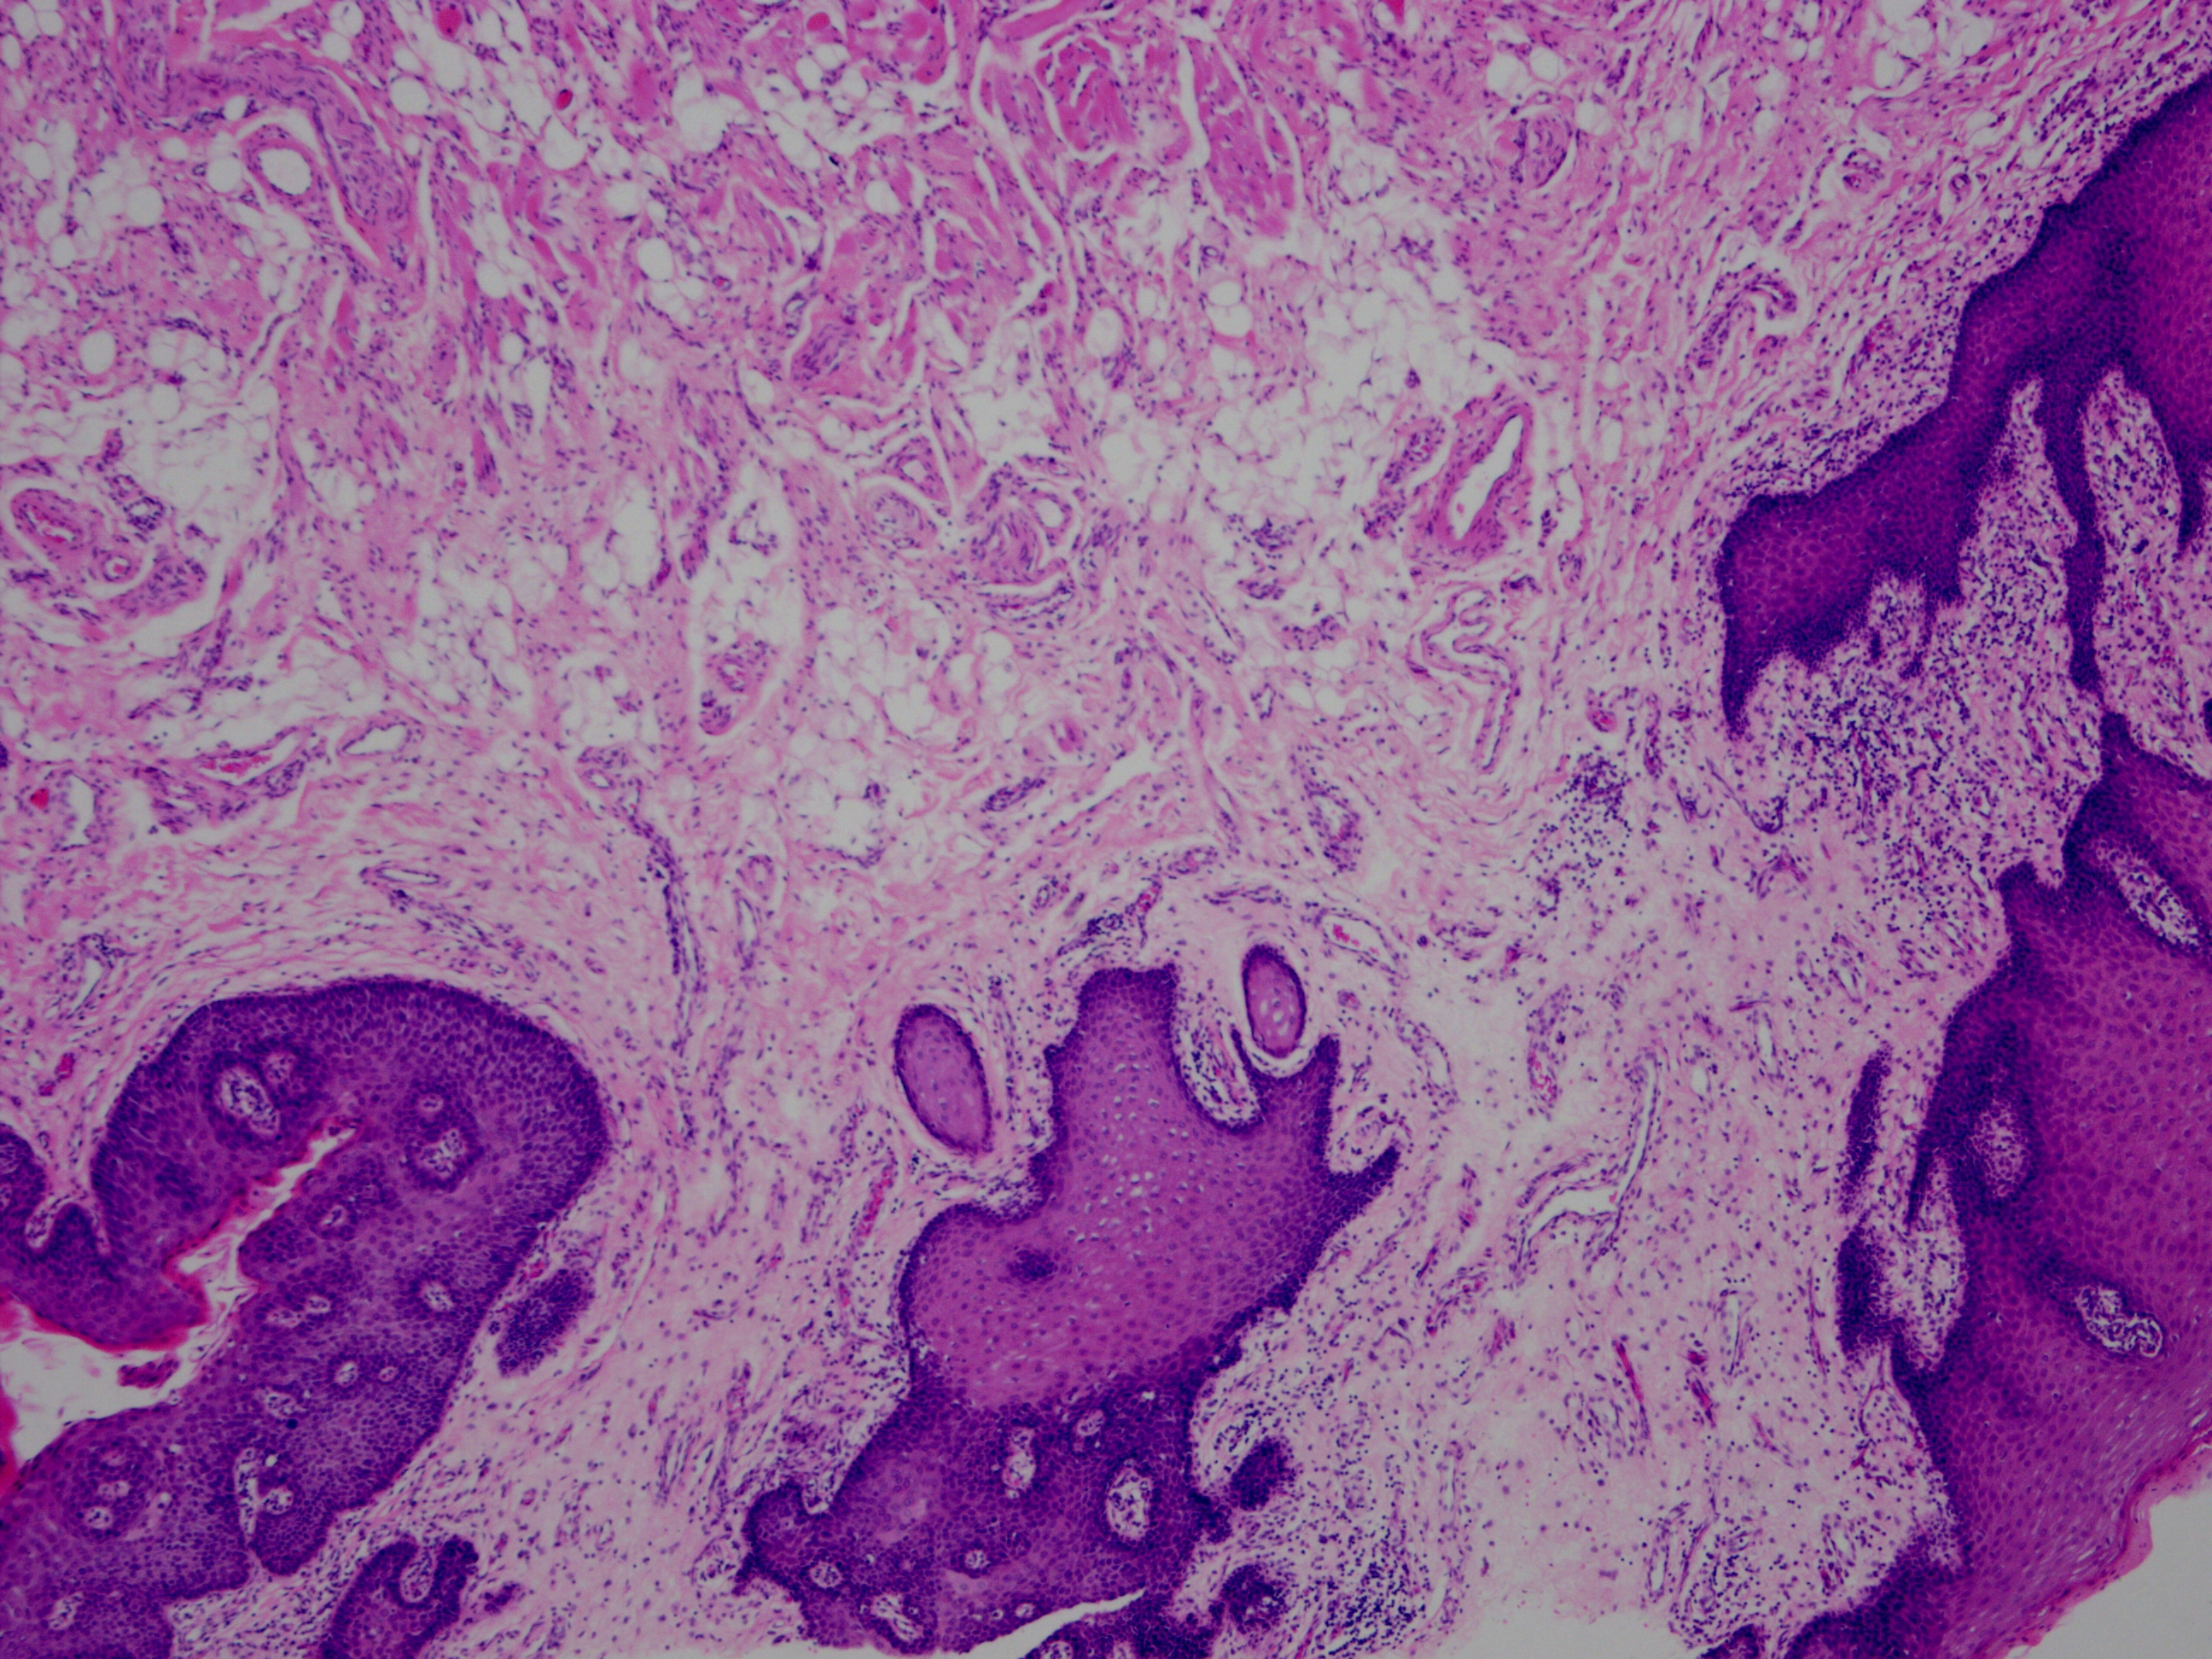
View 1: total magnification 40×.
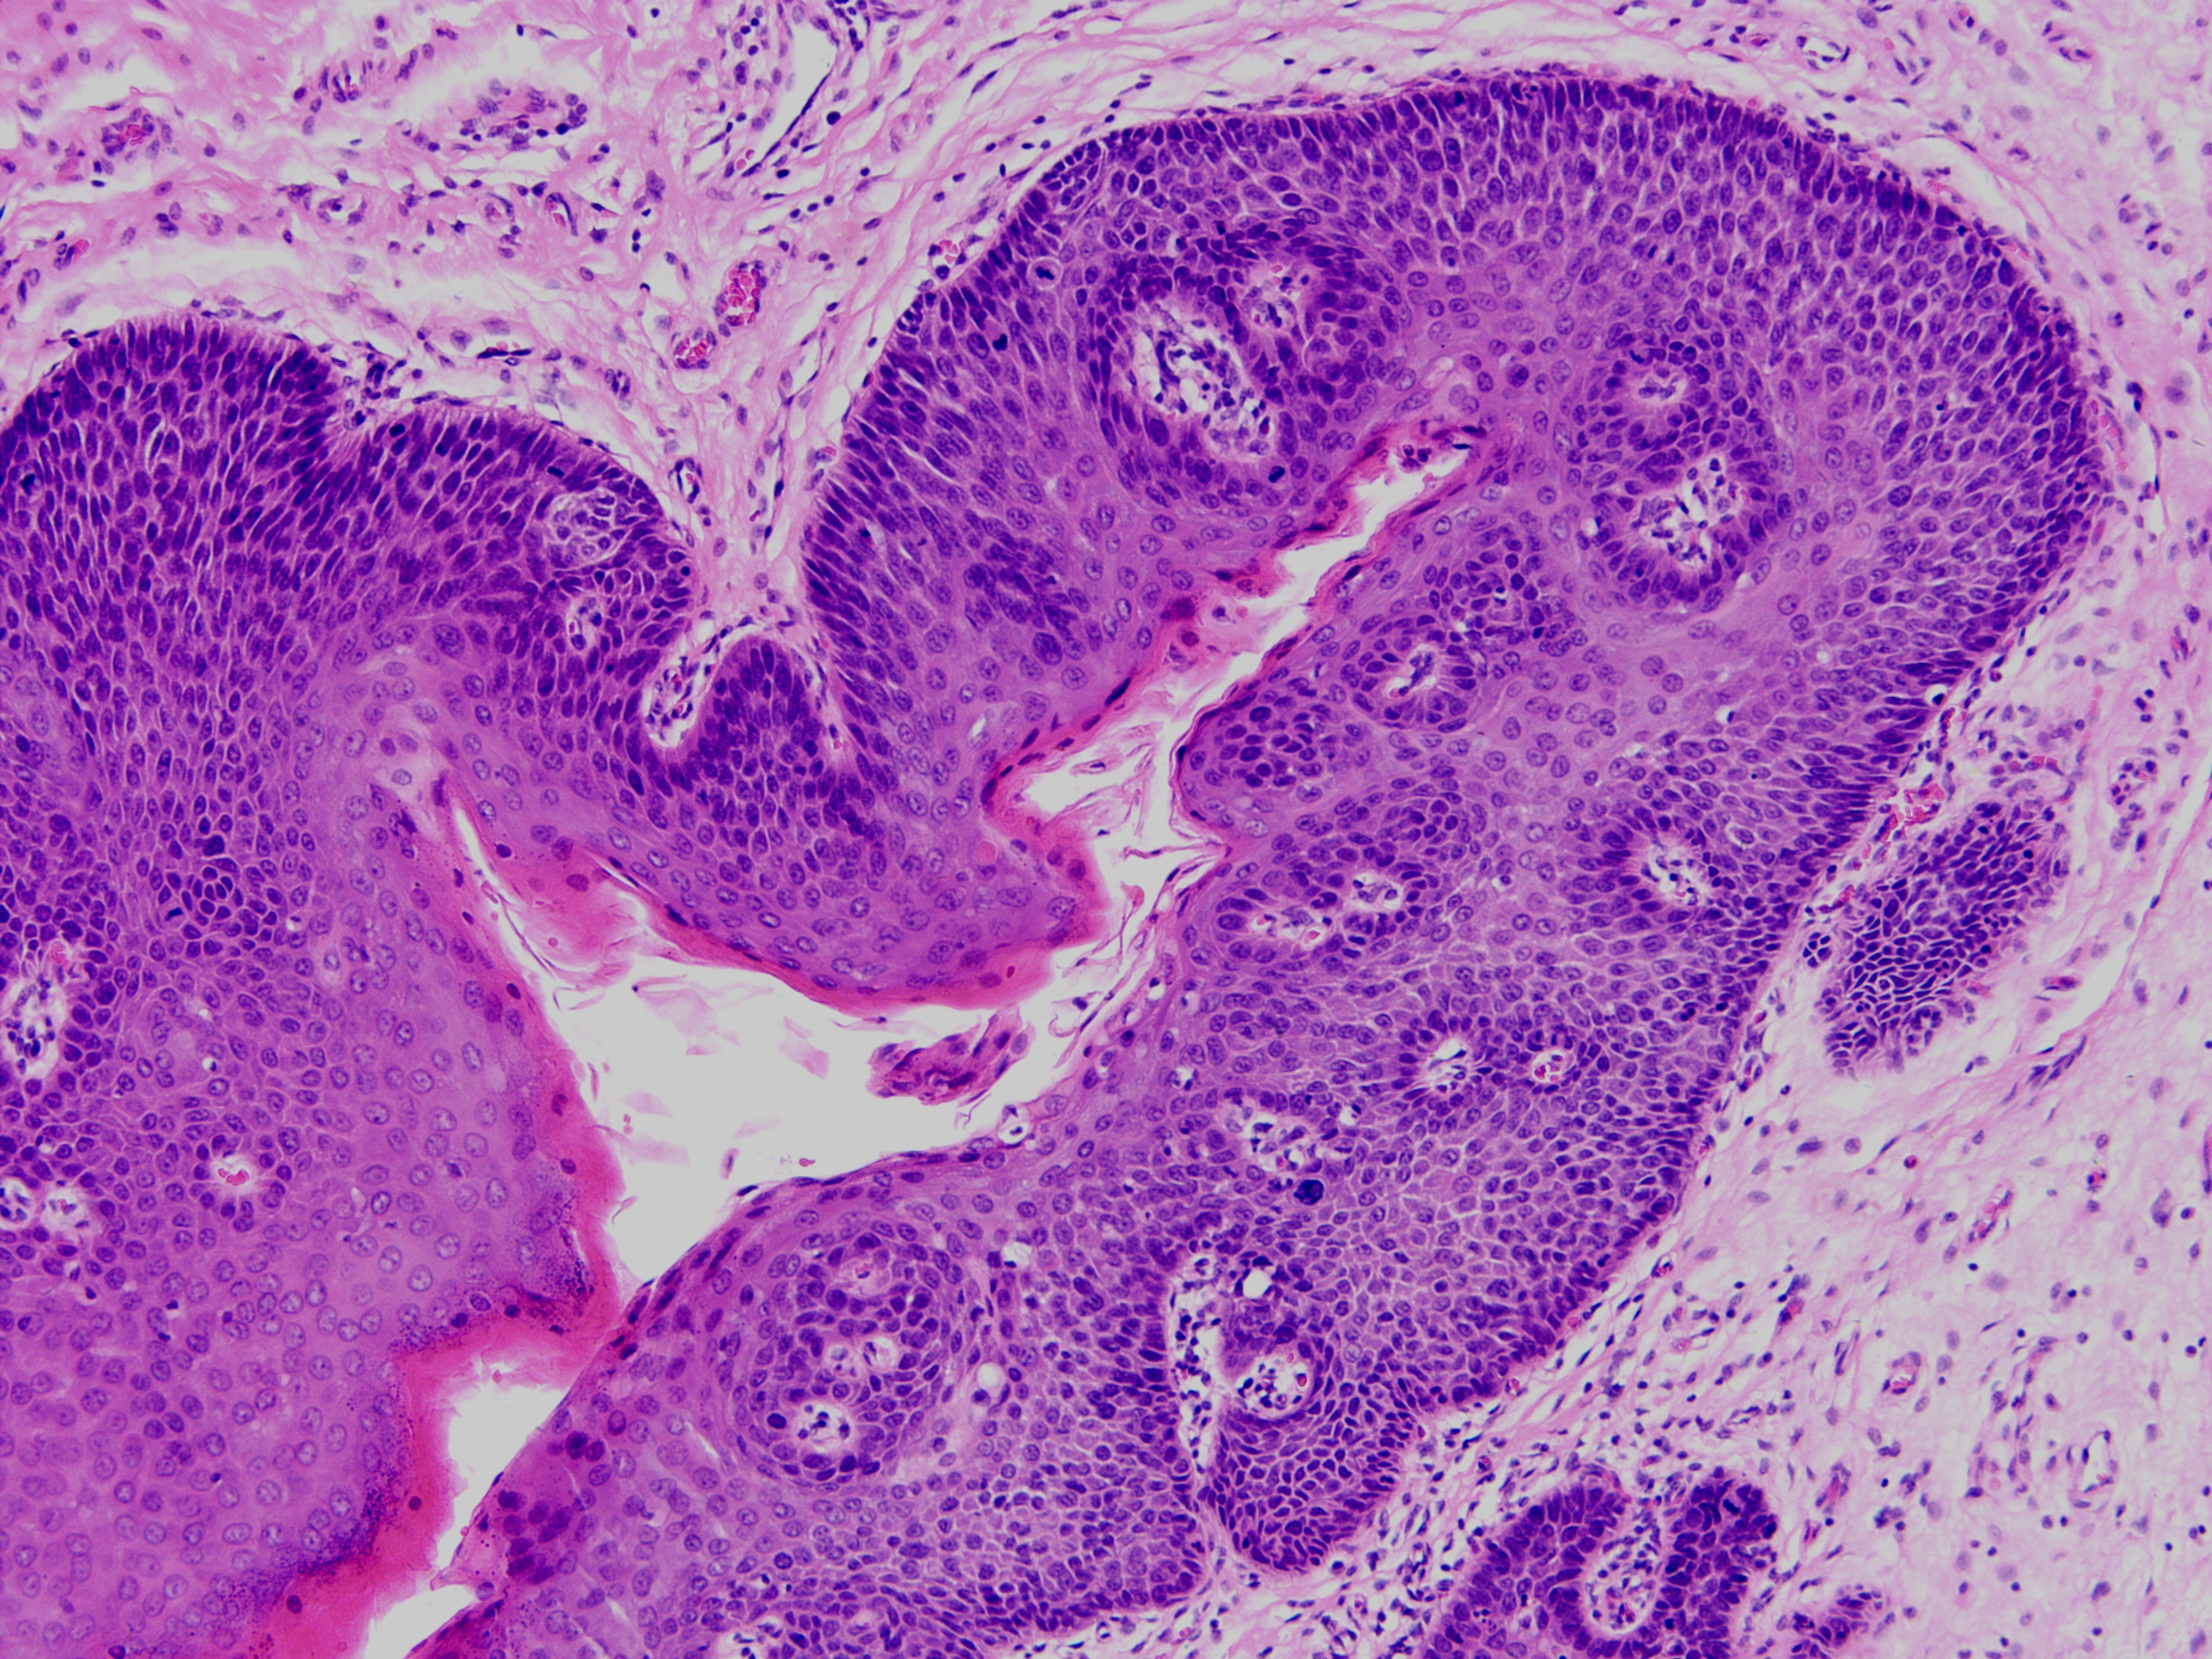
View 2: total magnification 100×.
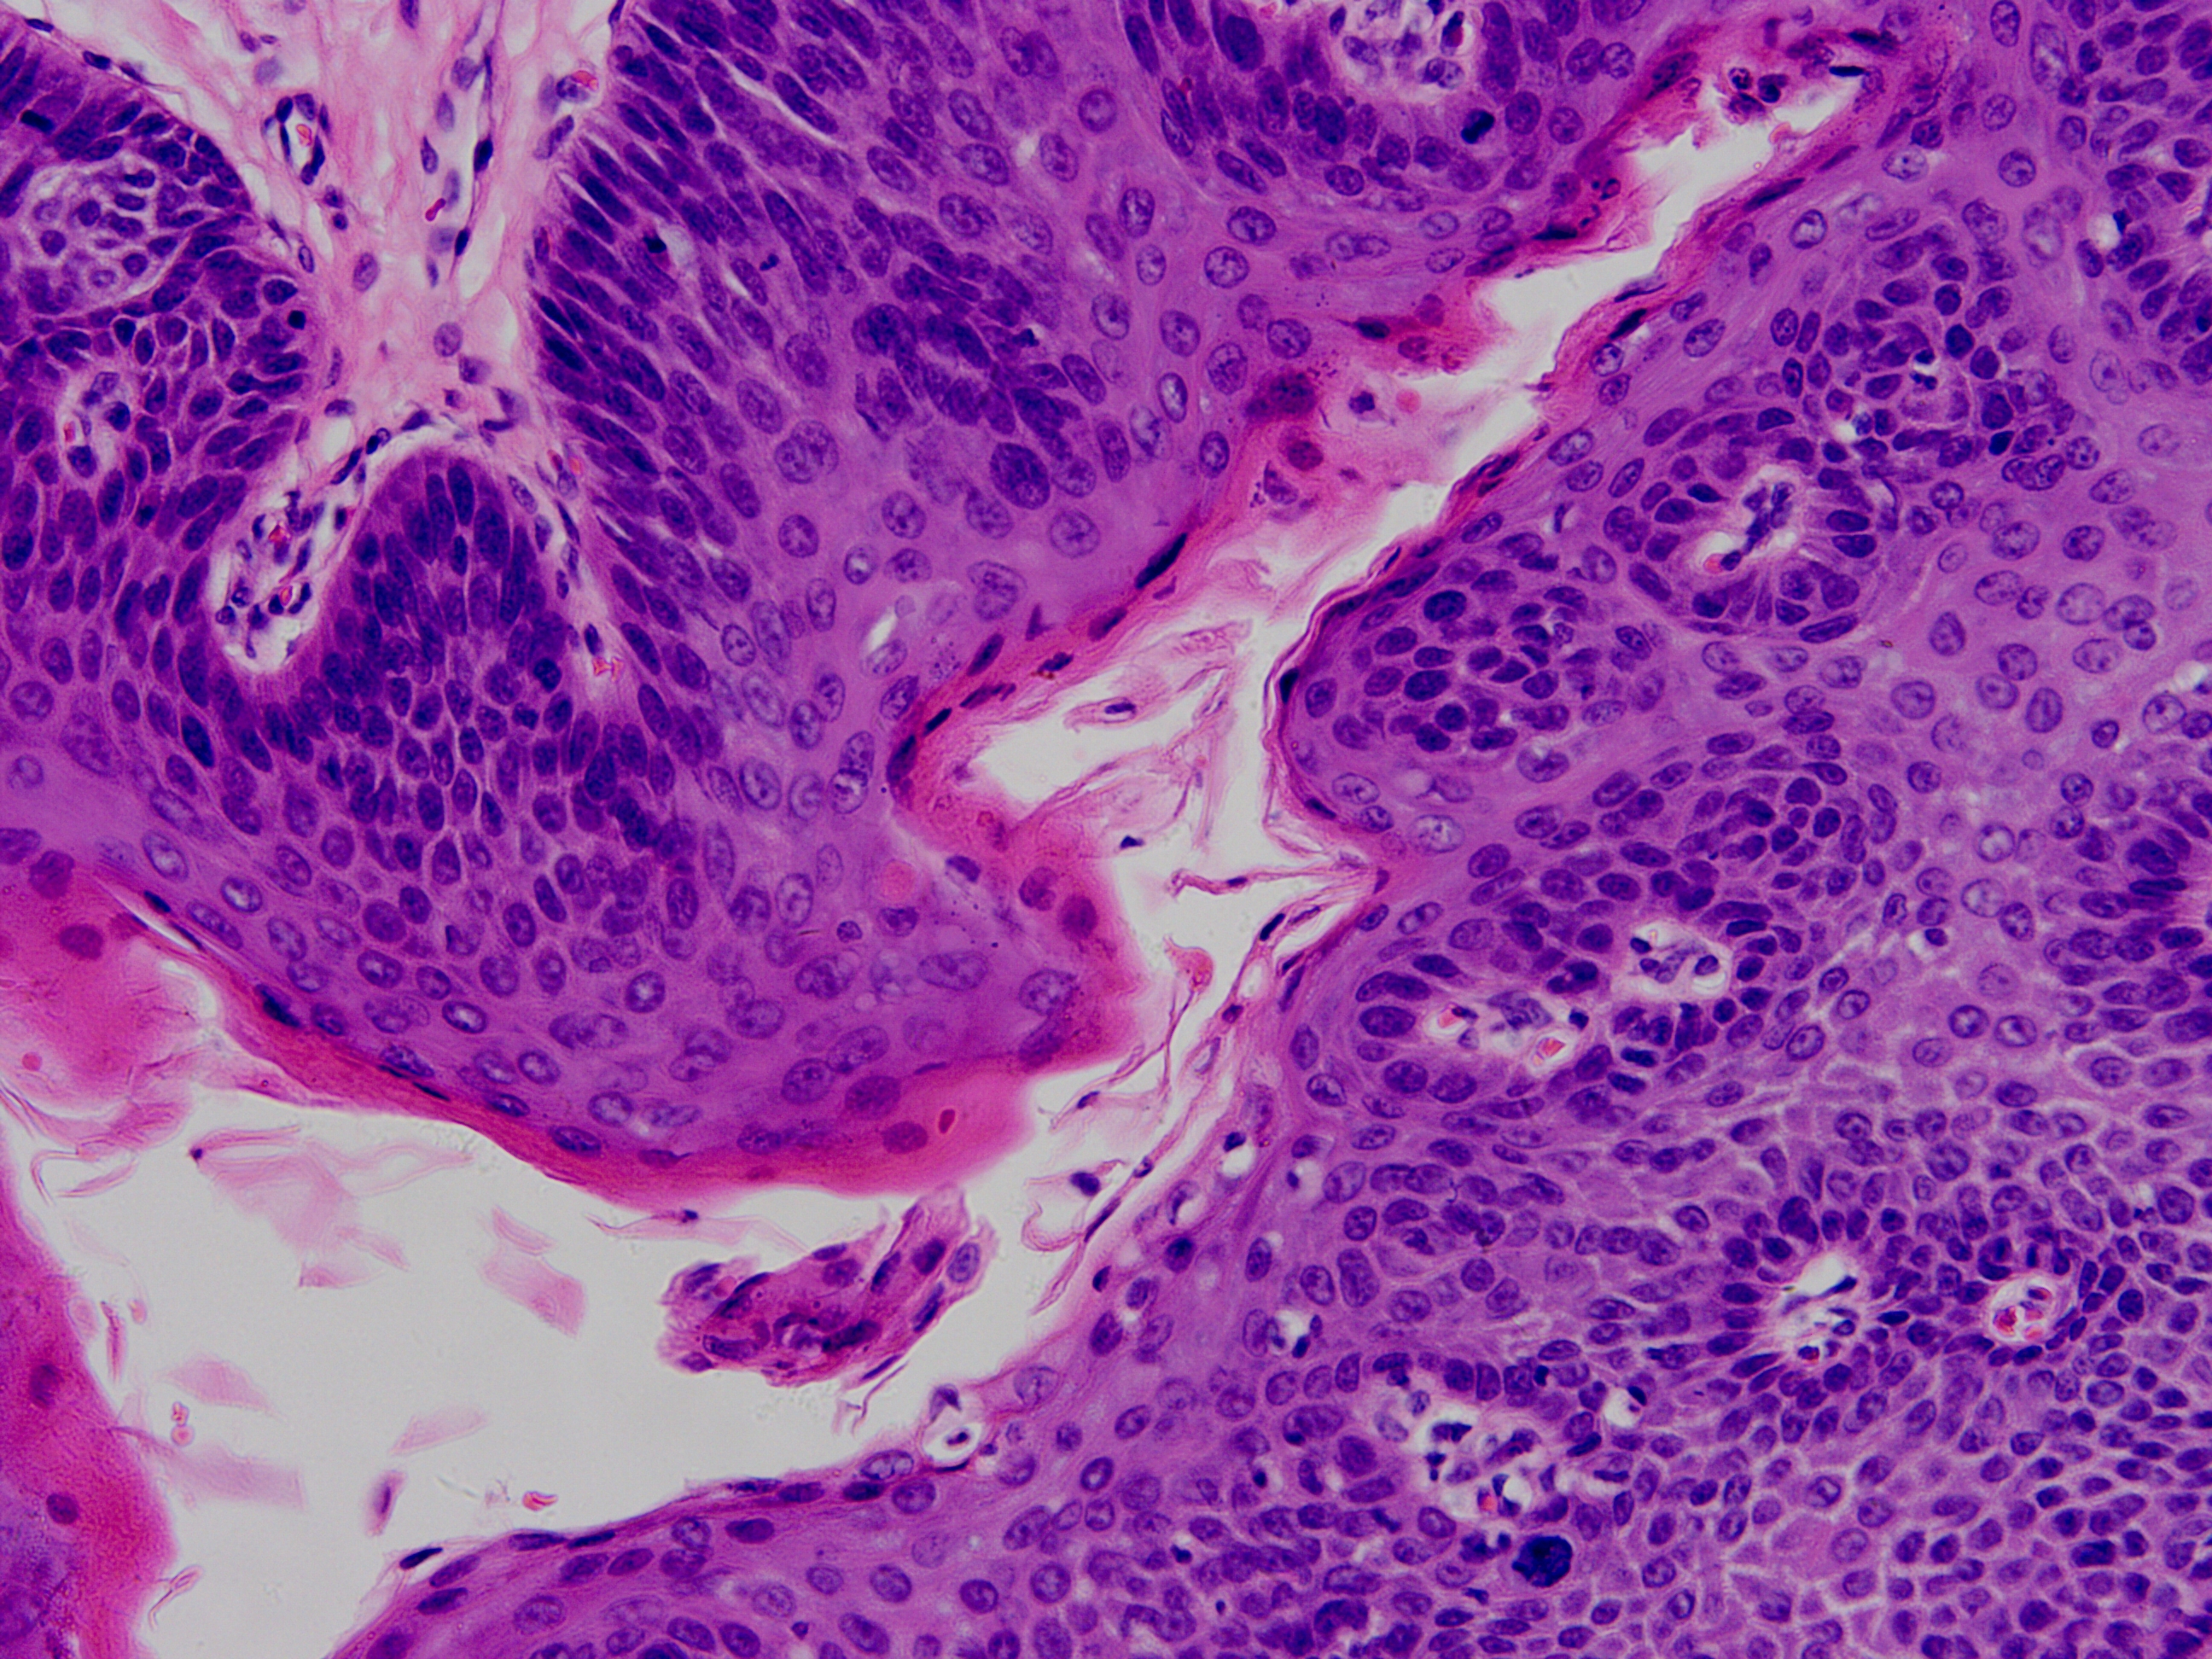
View 3: total magnification 200×.
Hematoxylin and eosin section from the tongue, with the tumor photographed through the microscope.
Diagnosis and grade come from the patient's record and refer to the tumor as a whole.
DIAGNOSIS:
Well differentiated oral squamous cell carcinoma.